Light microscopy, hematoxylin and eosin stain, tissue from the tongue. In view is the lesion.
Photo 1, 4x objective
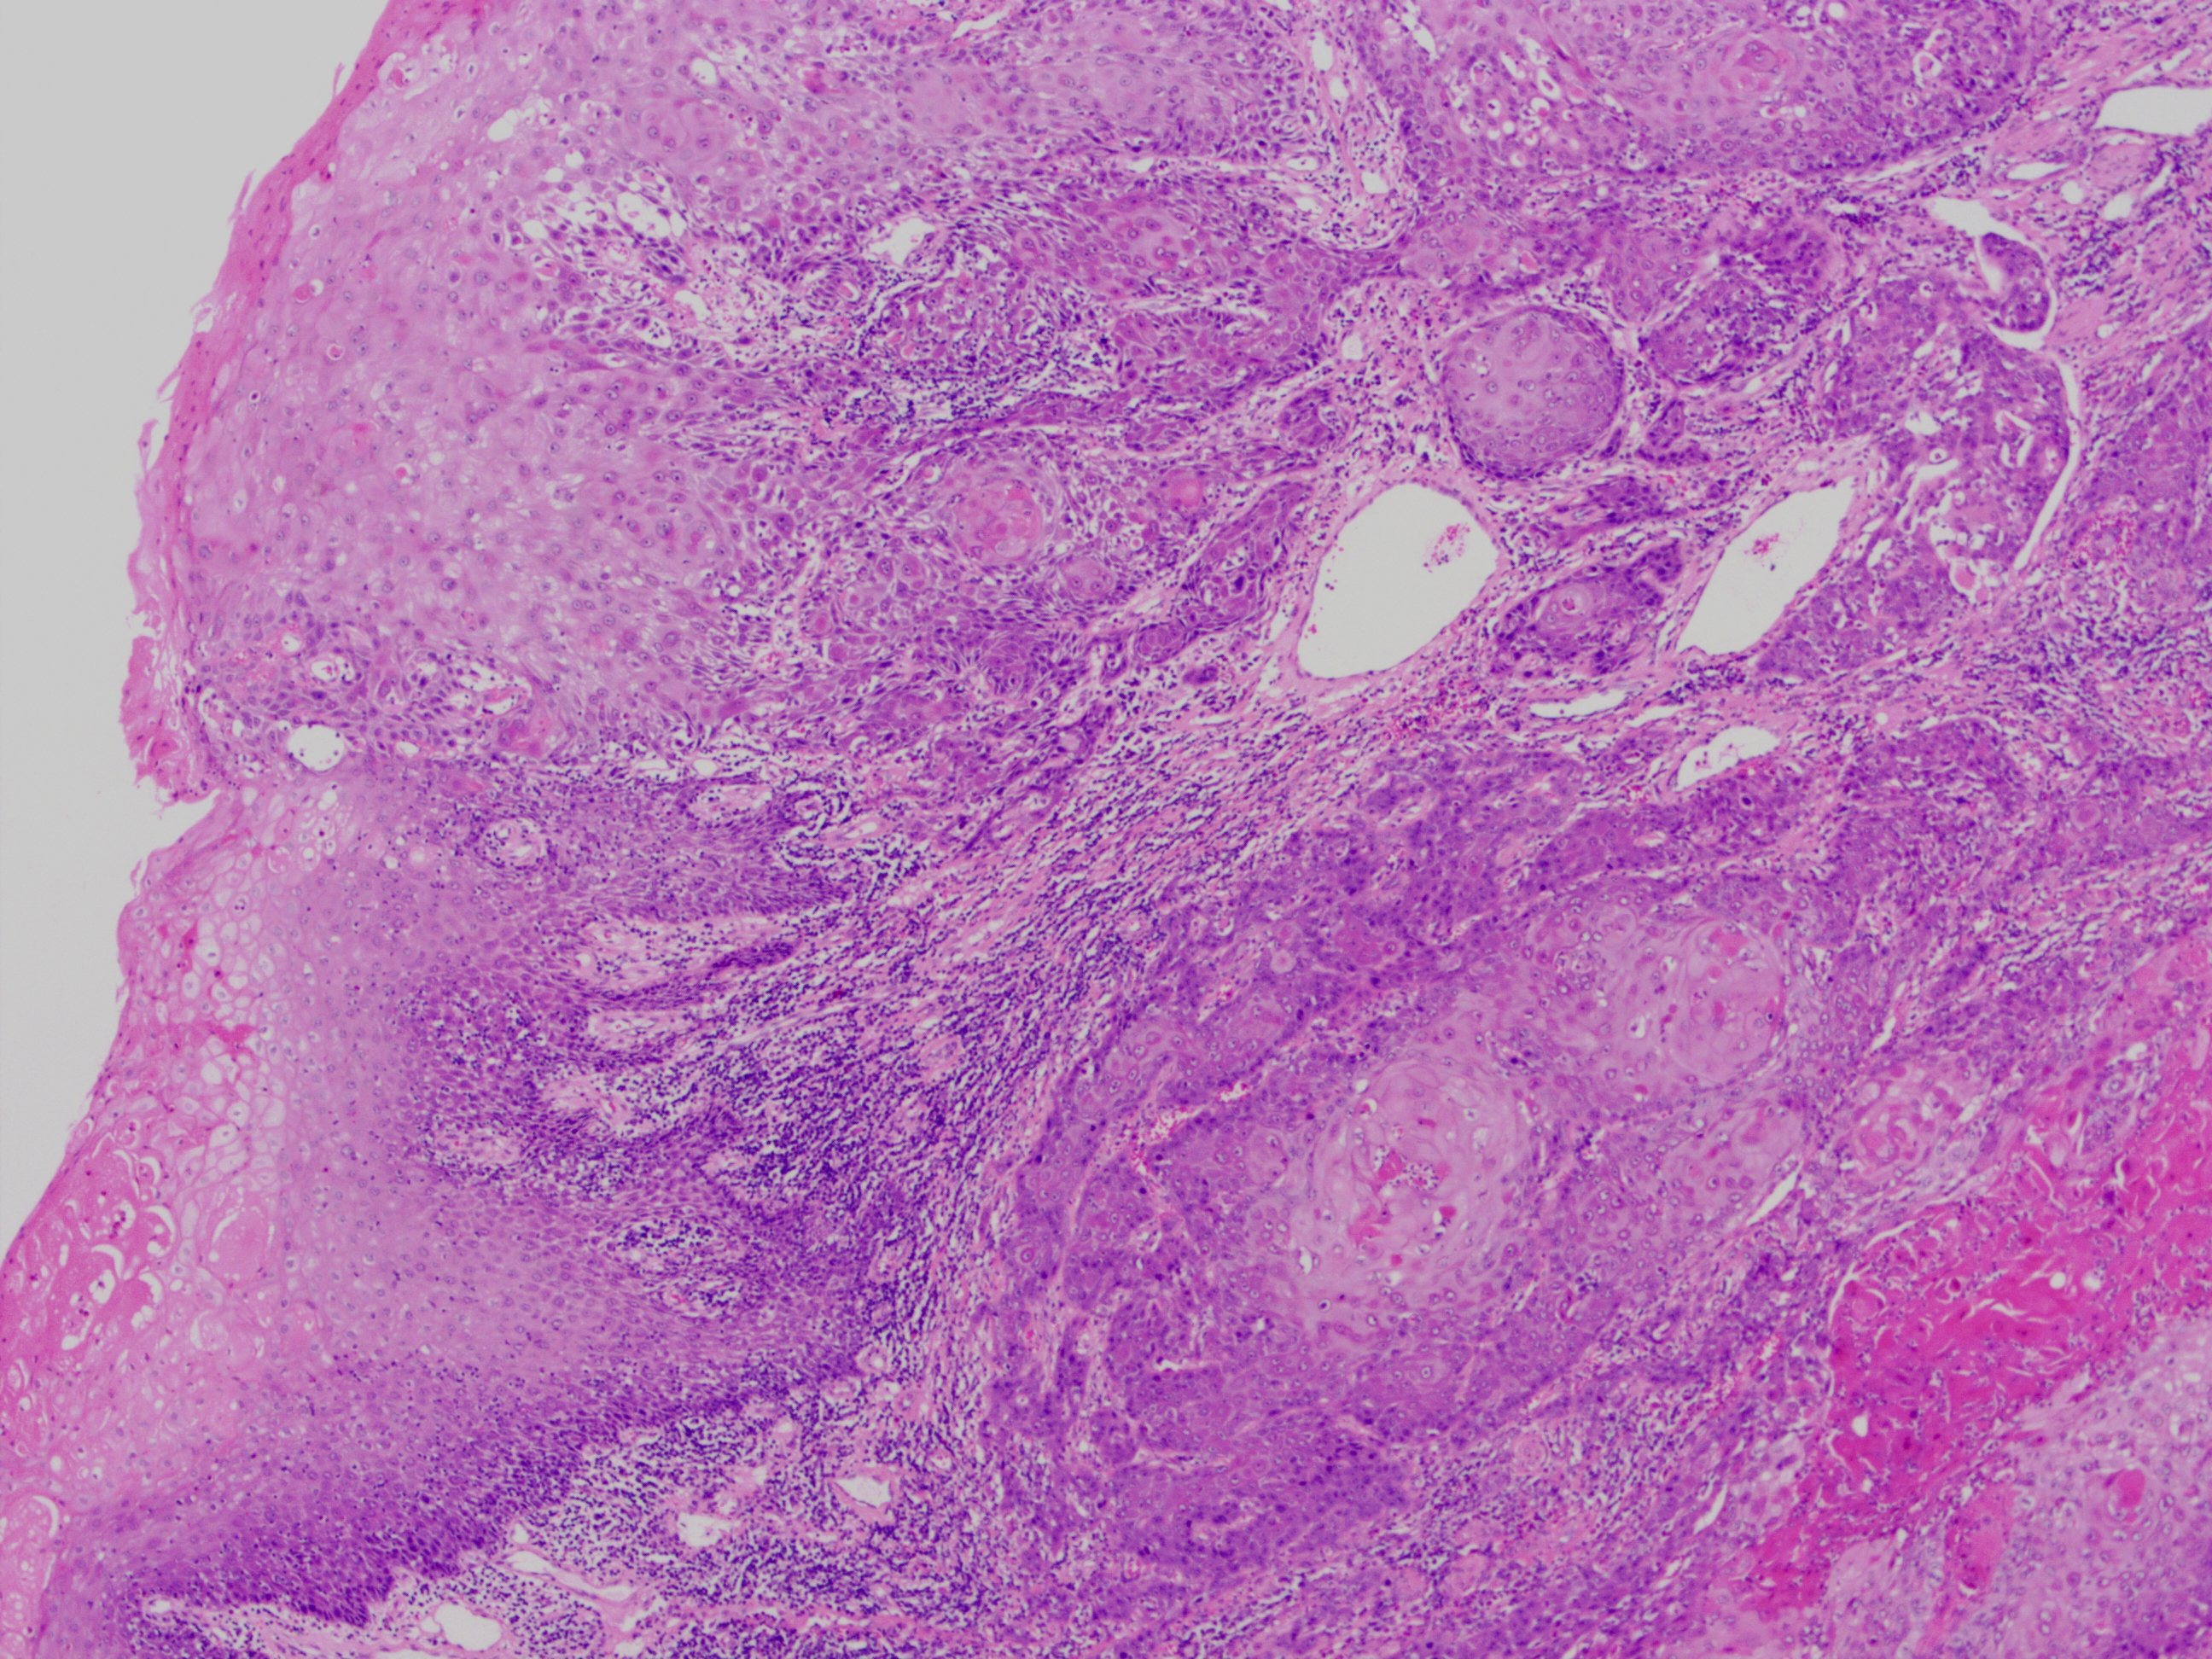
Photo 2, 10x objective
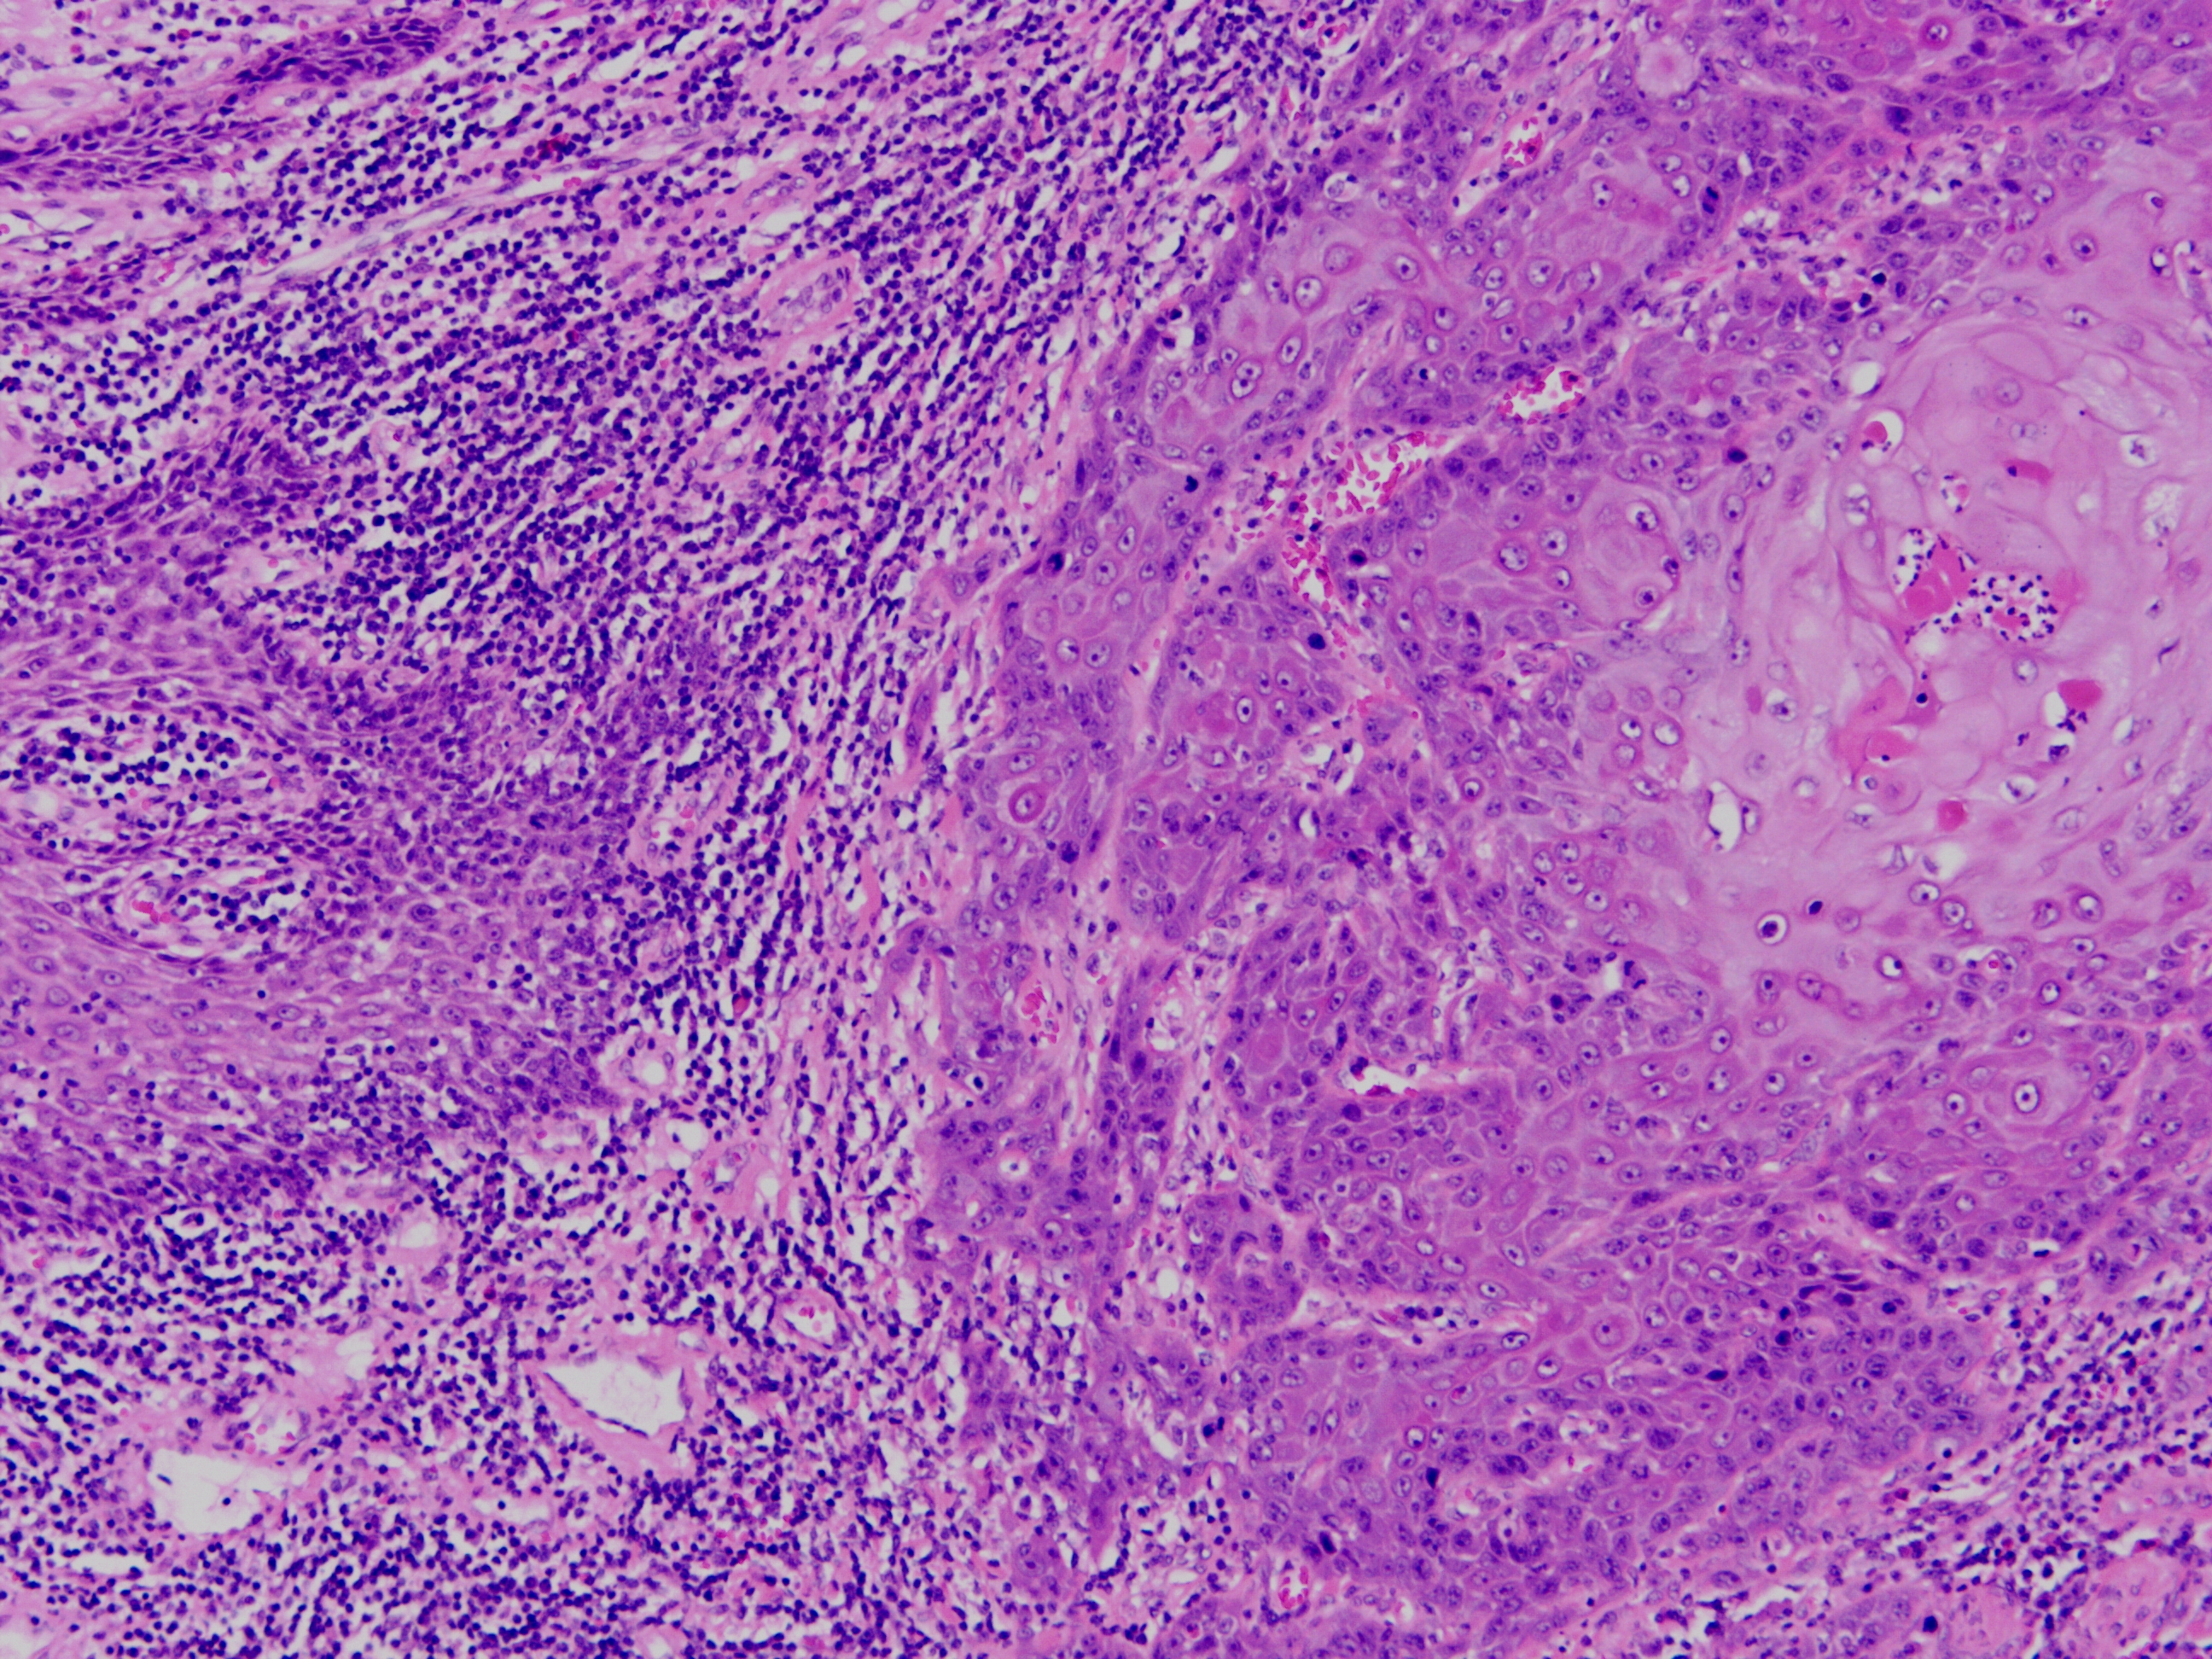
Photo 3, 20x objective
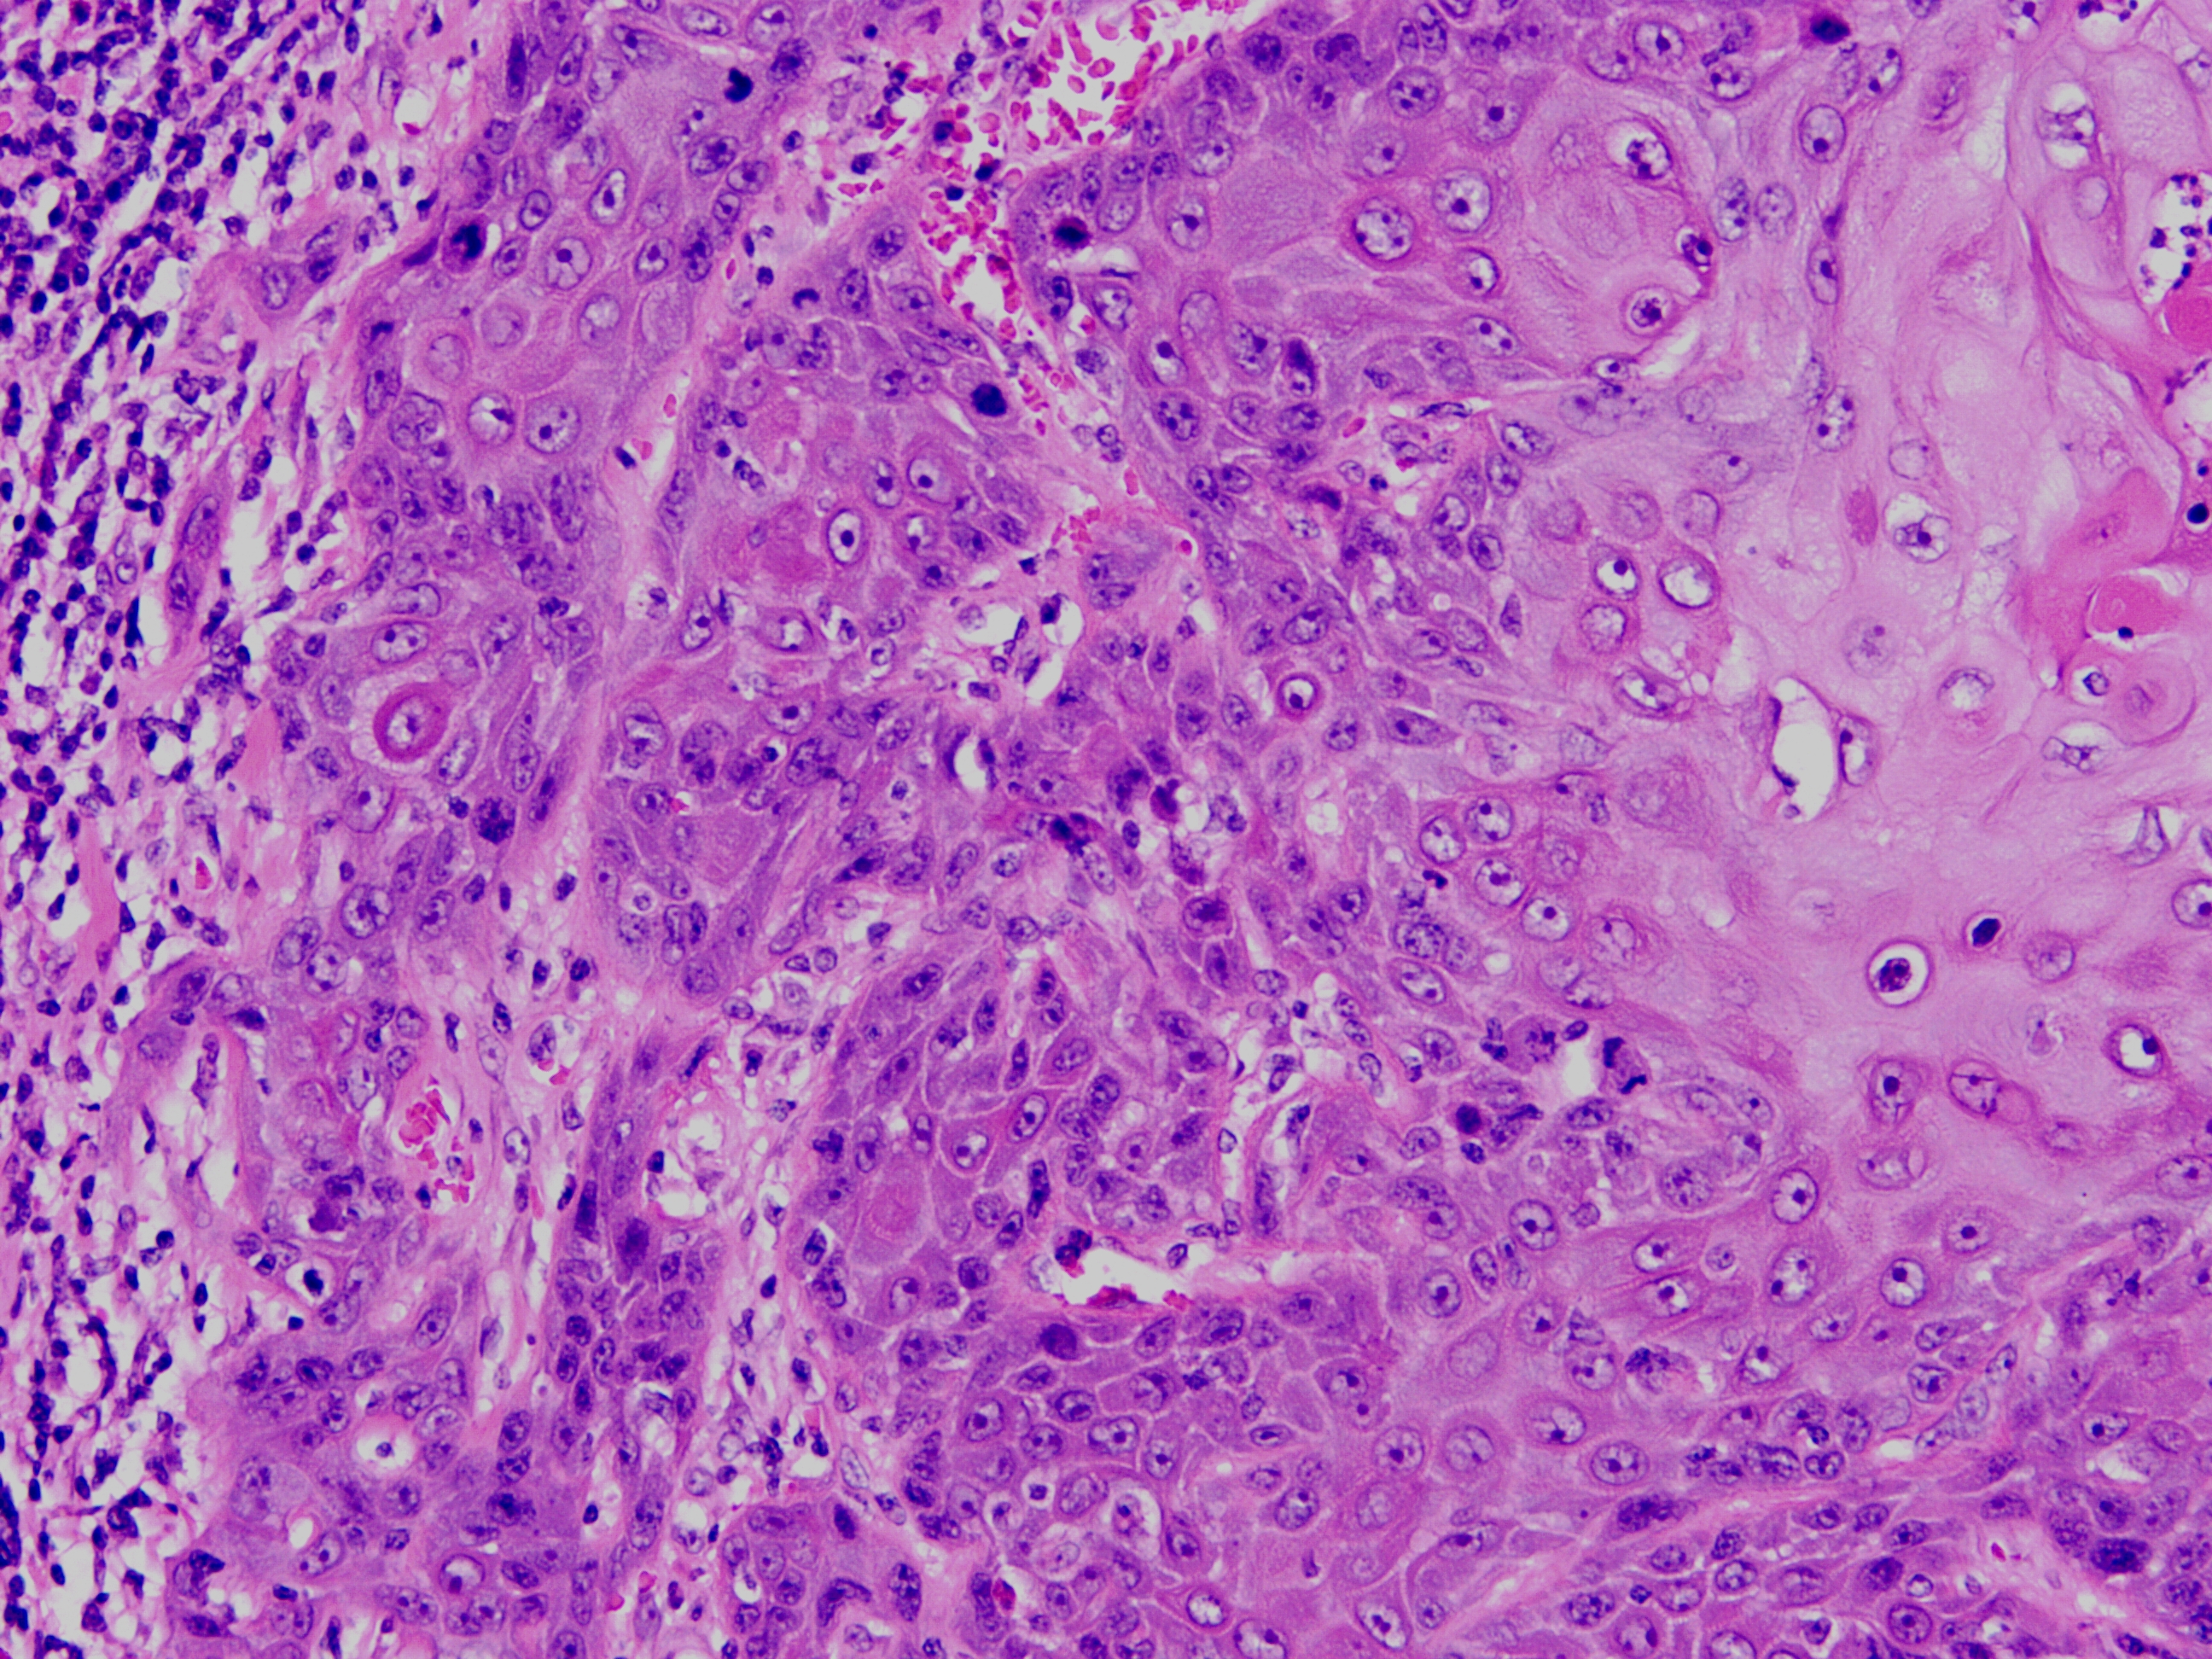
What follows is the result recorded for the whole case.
Diagnosis: oral squamous cell carcinoma
Differentiation: moderately differentiated